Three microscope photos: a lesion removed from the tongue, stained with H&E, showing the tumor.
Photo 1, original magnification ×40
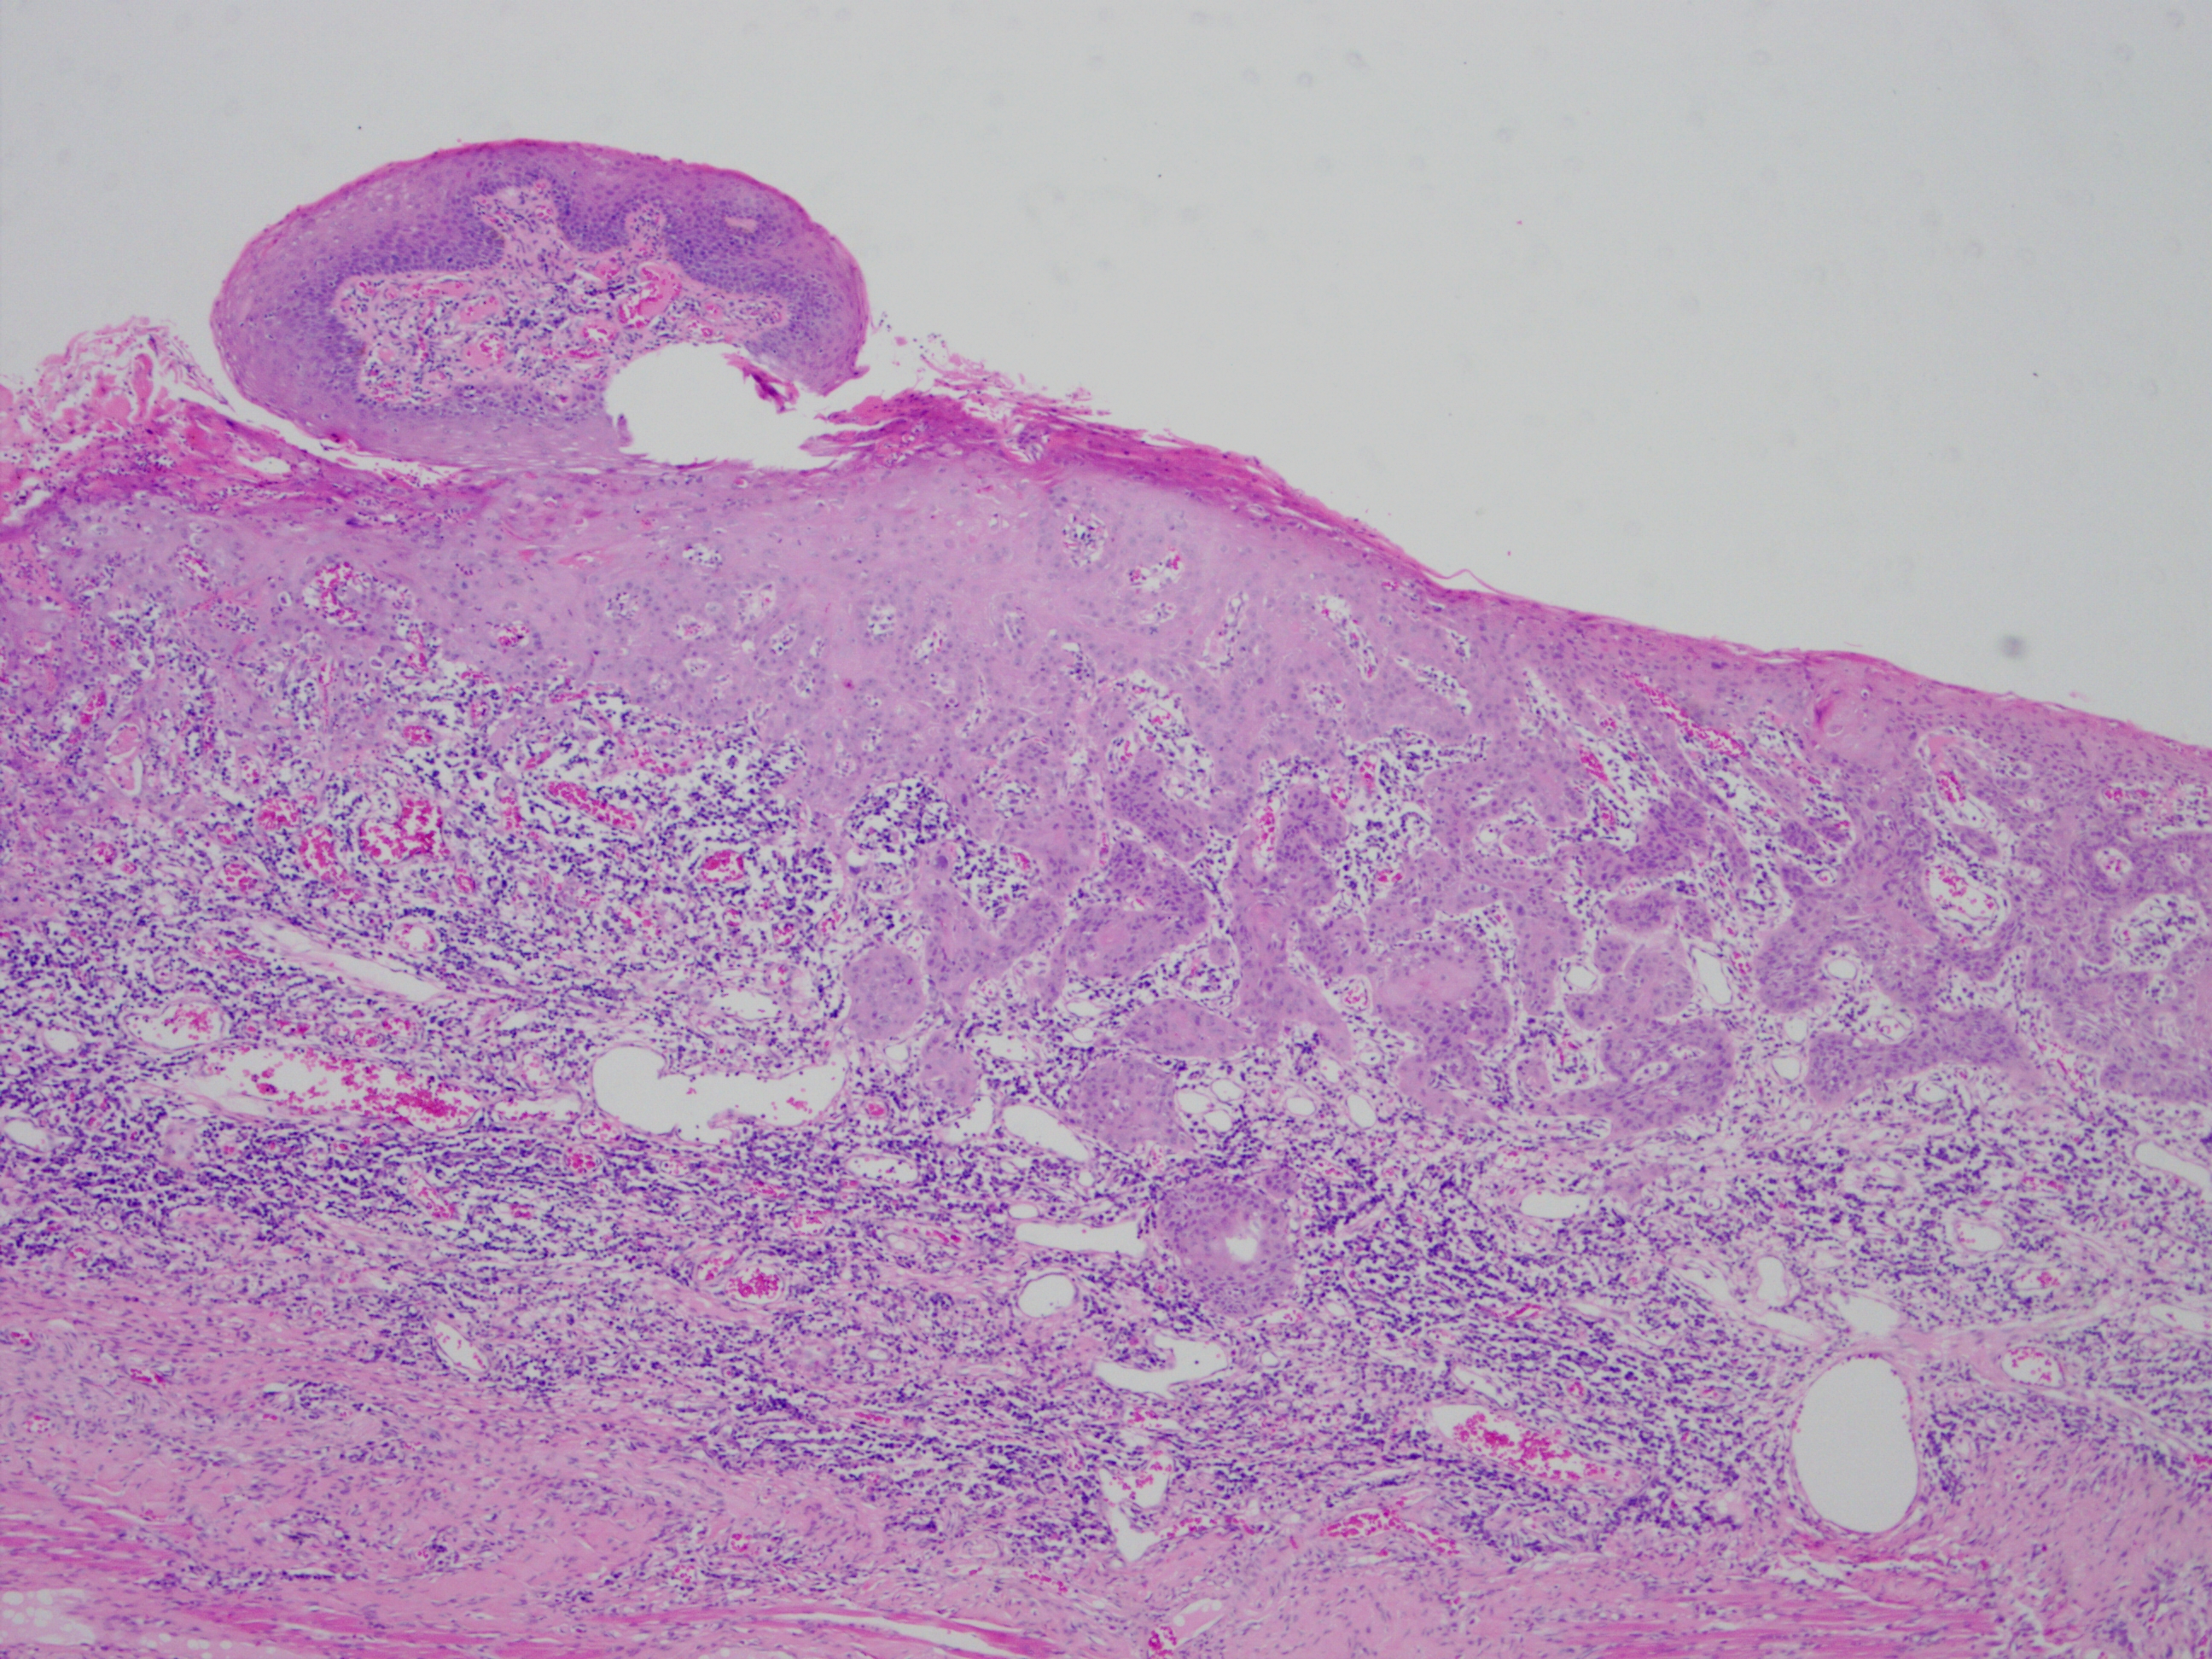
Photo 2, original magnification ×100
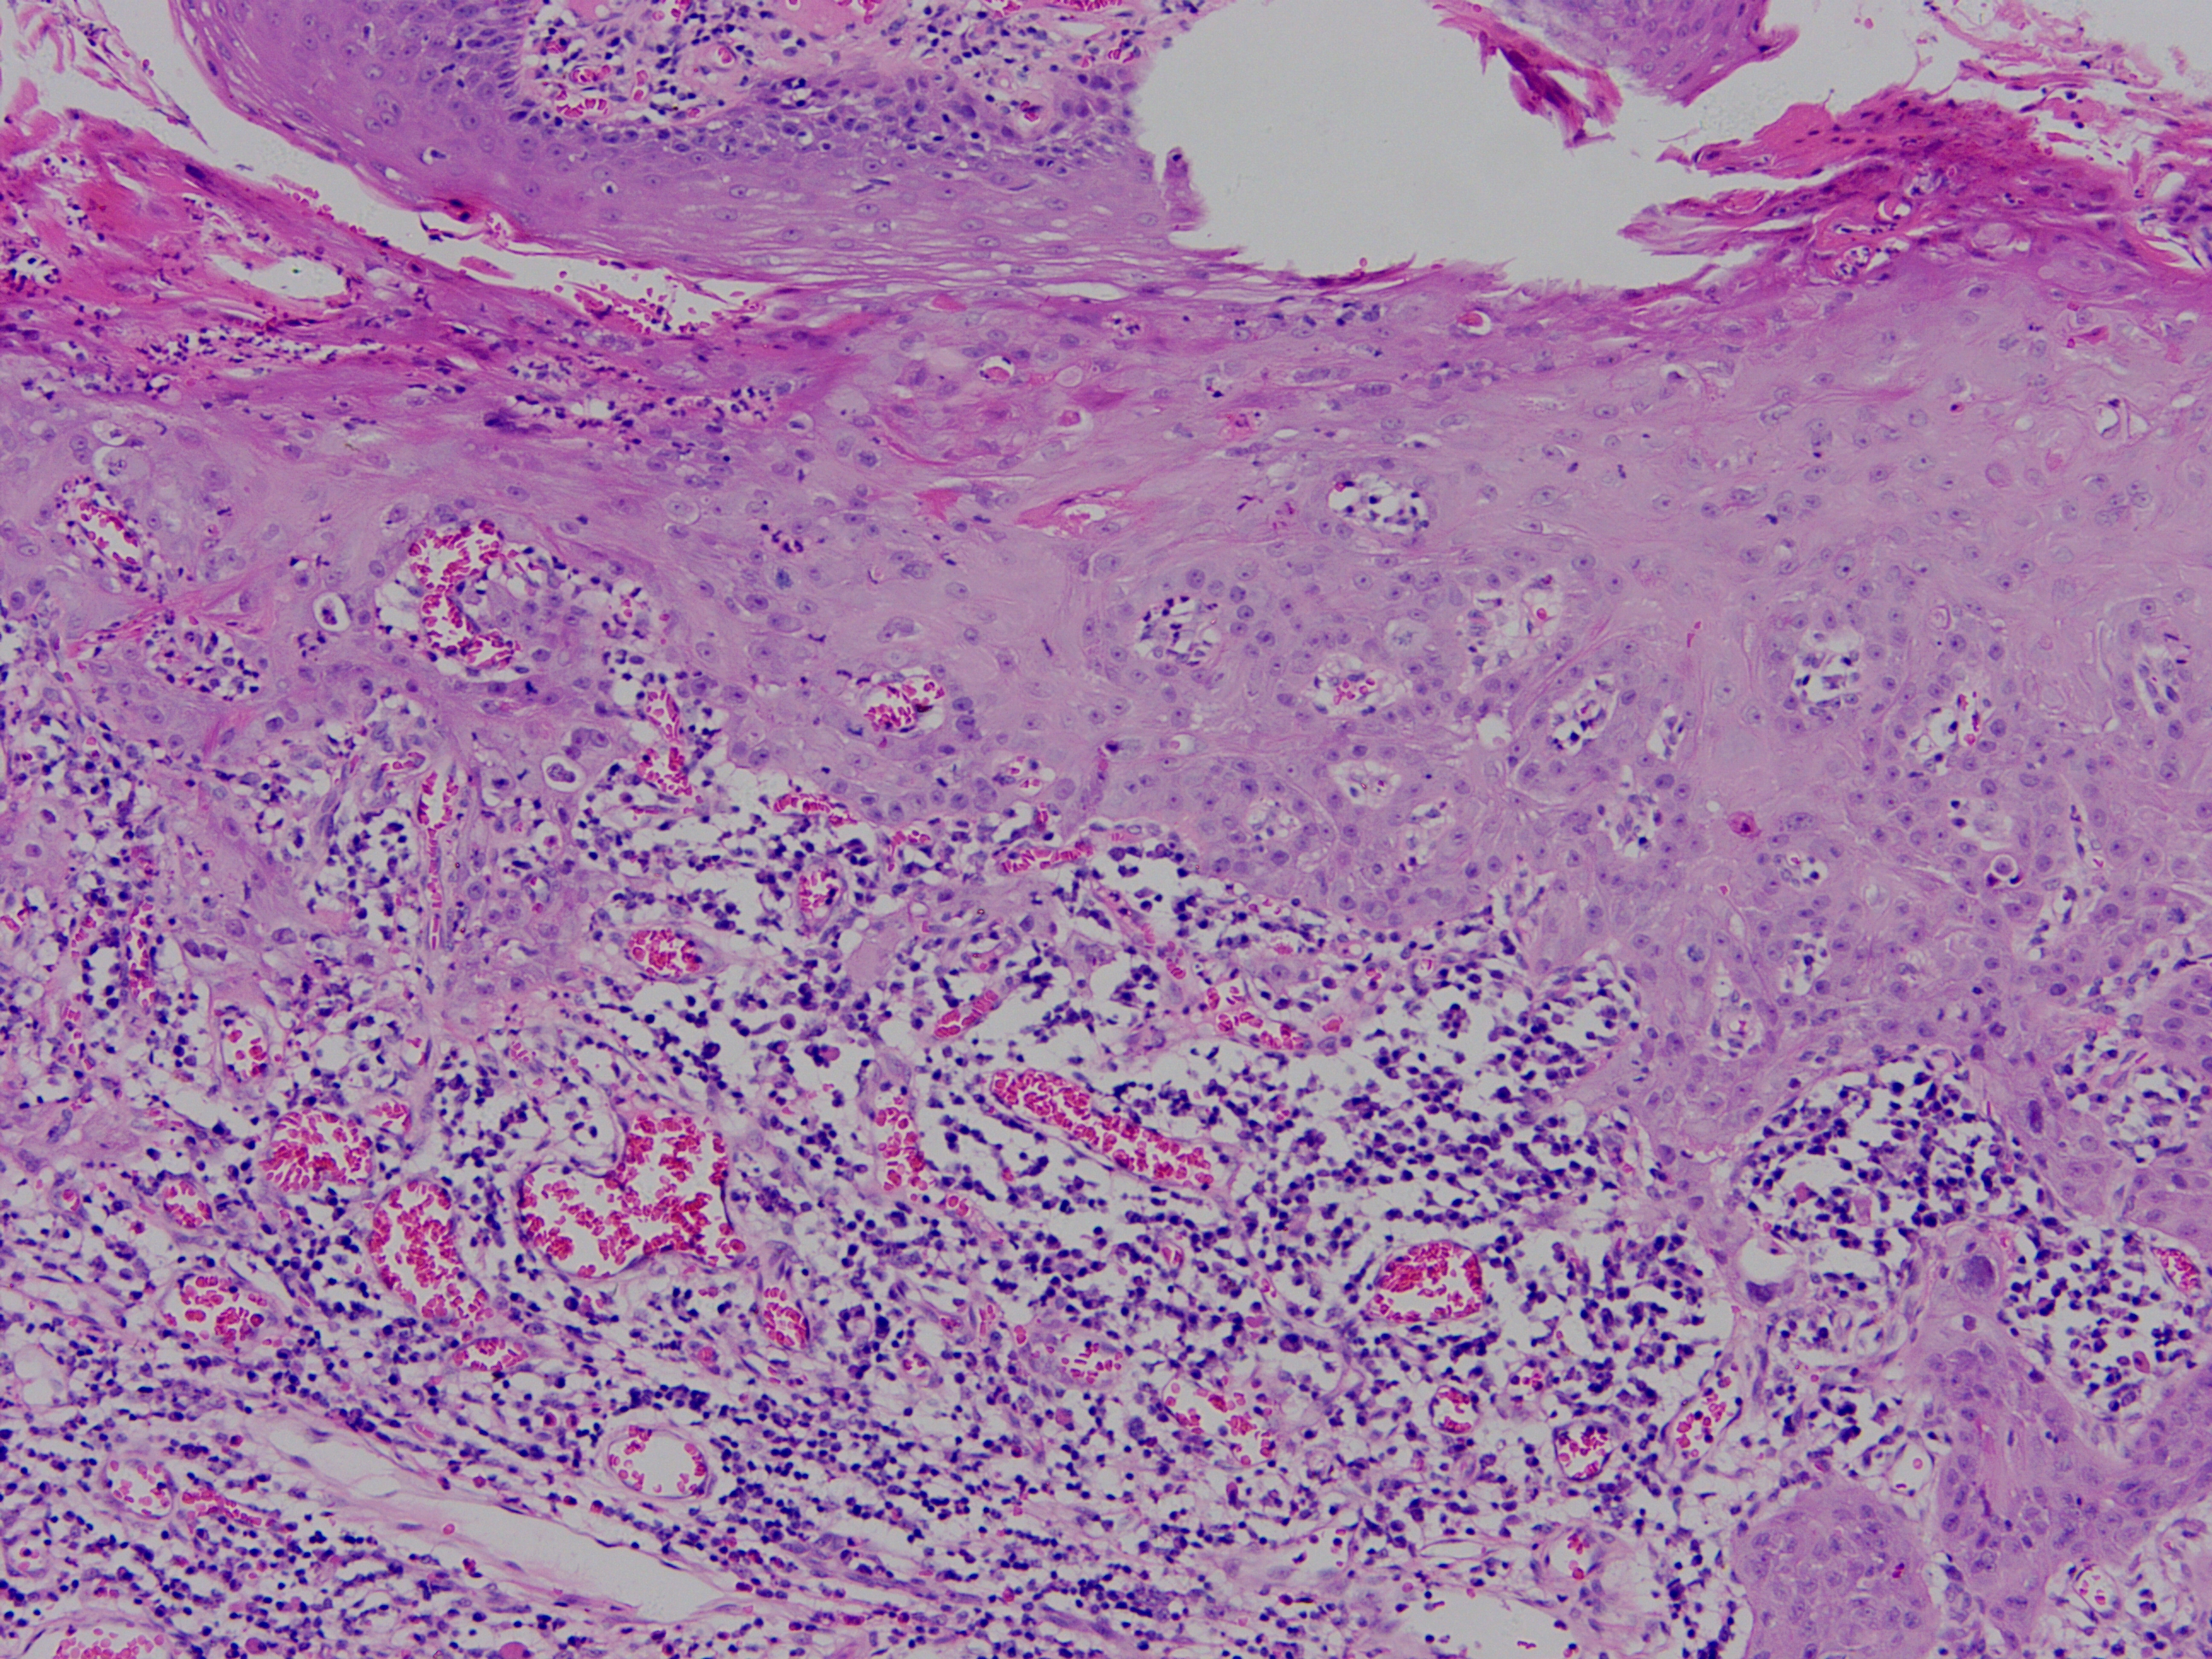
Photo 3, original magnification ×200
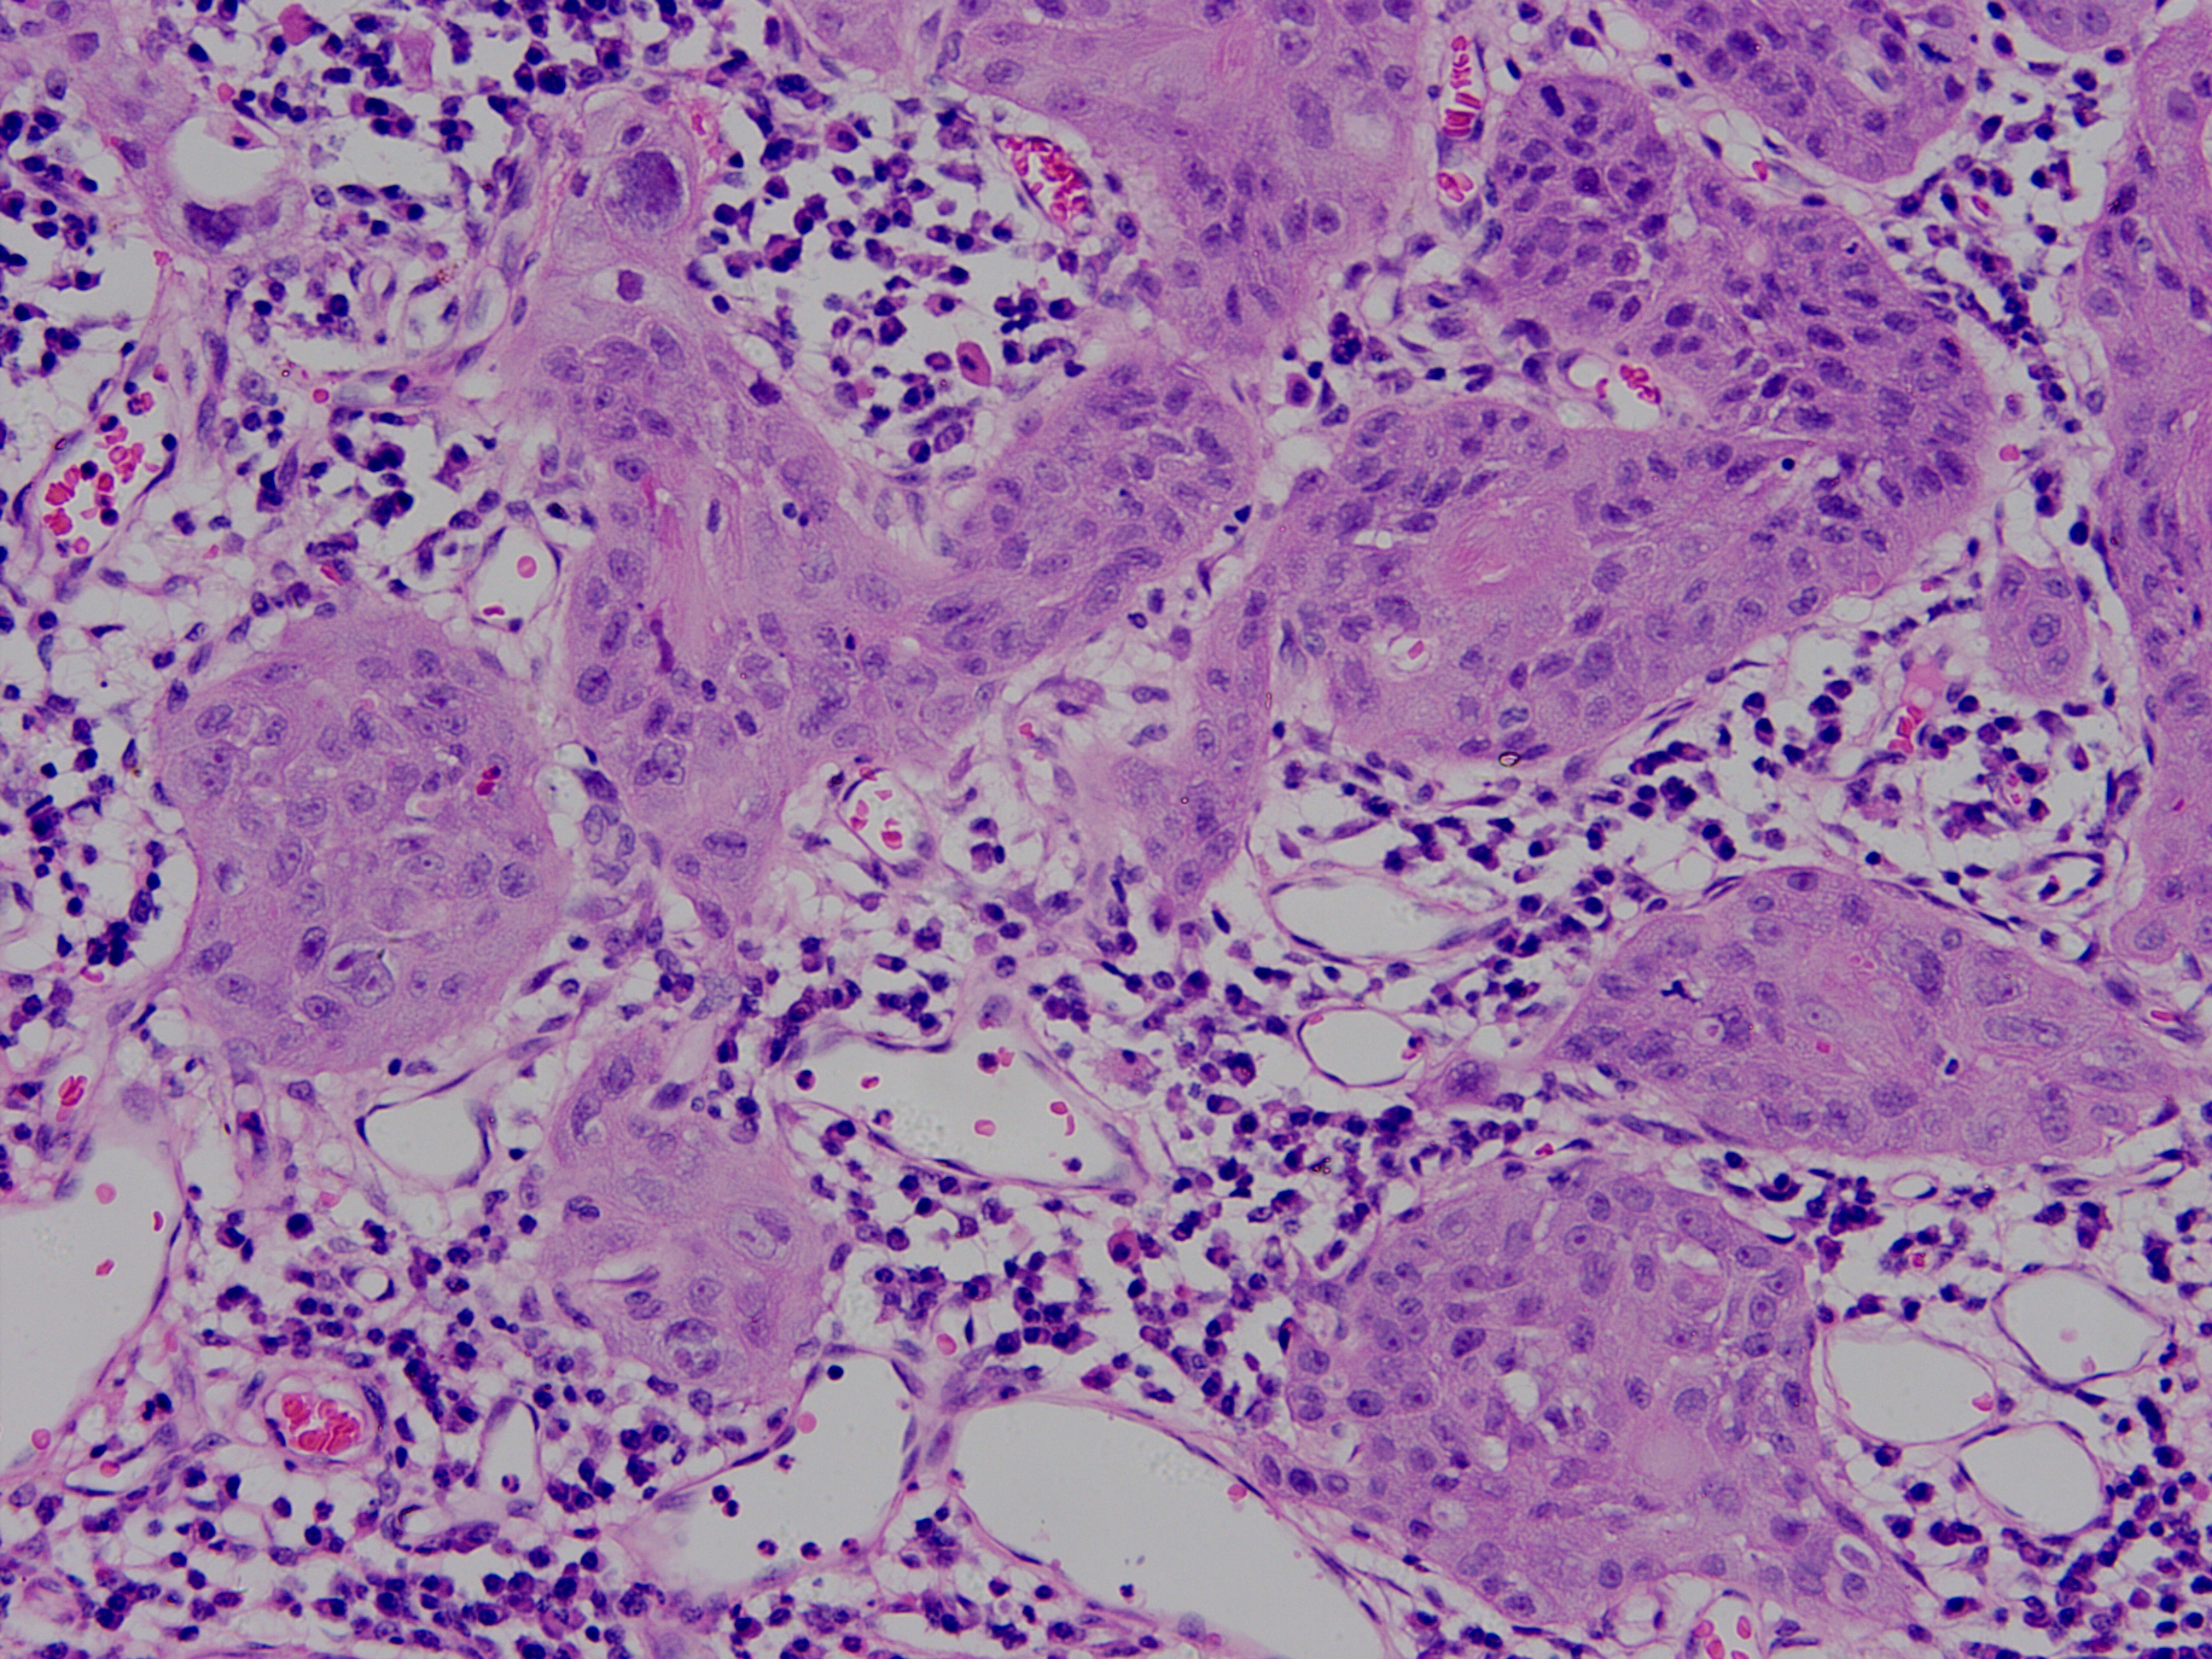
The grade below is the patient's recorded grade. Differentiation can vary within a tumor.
Diagnosis: oral squamous cell carcinoma
Tumor differentiation: well differentiated